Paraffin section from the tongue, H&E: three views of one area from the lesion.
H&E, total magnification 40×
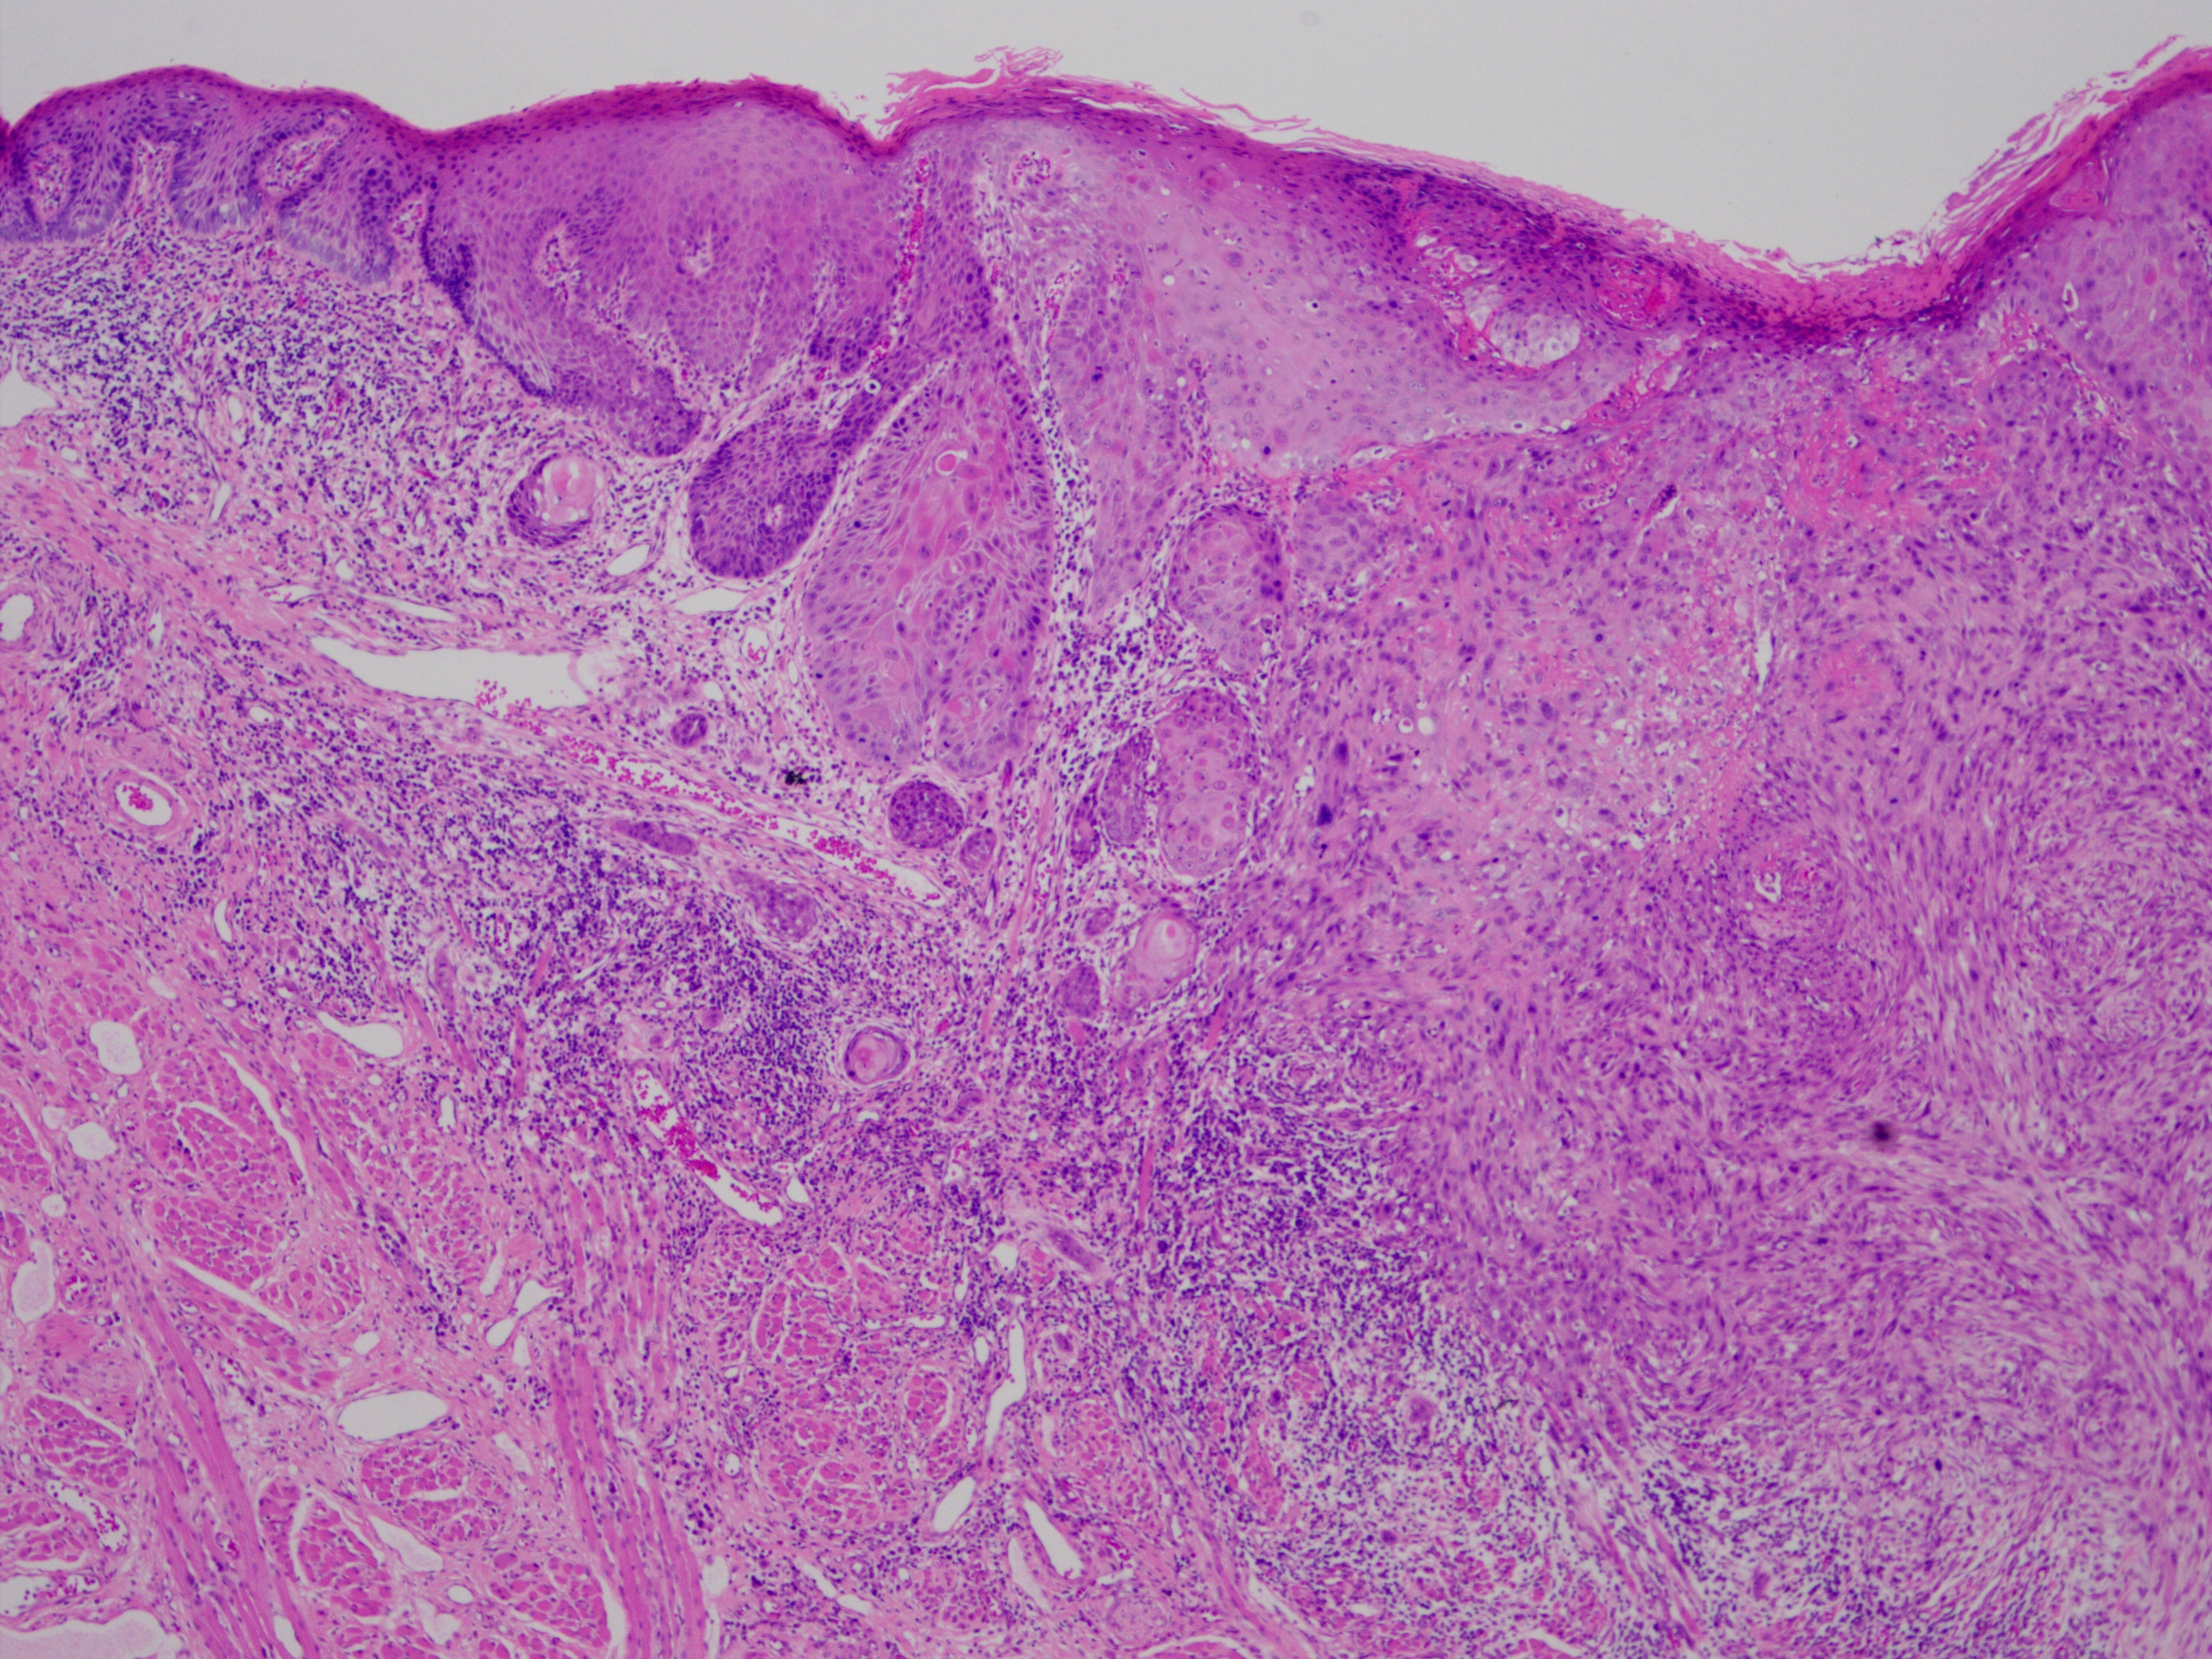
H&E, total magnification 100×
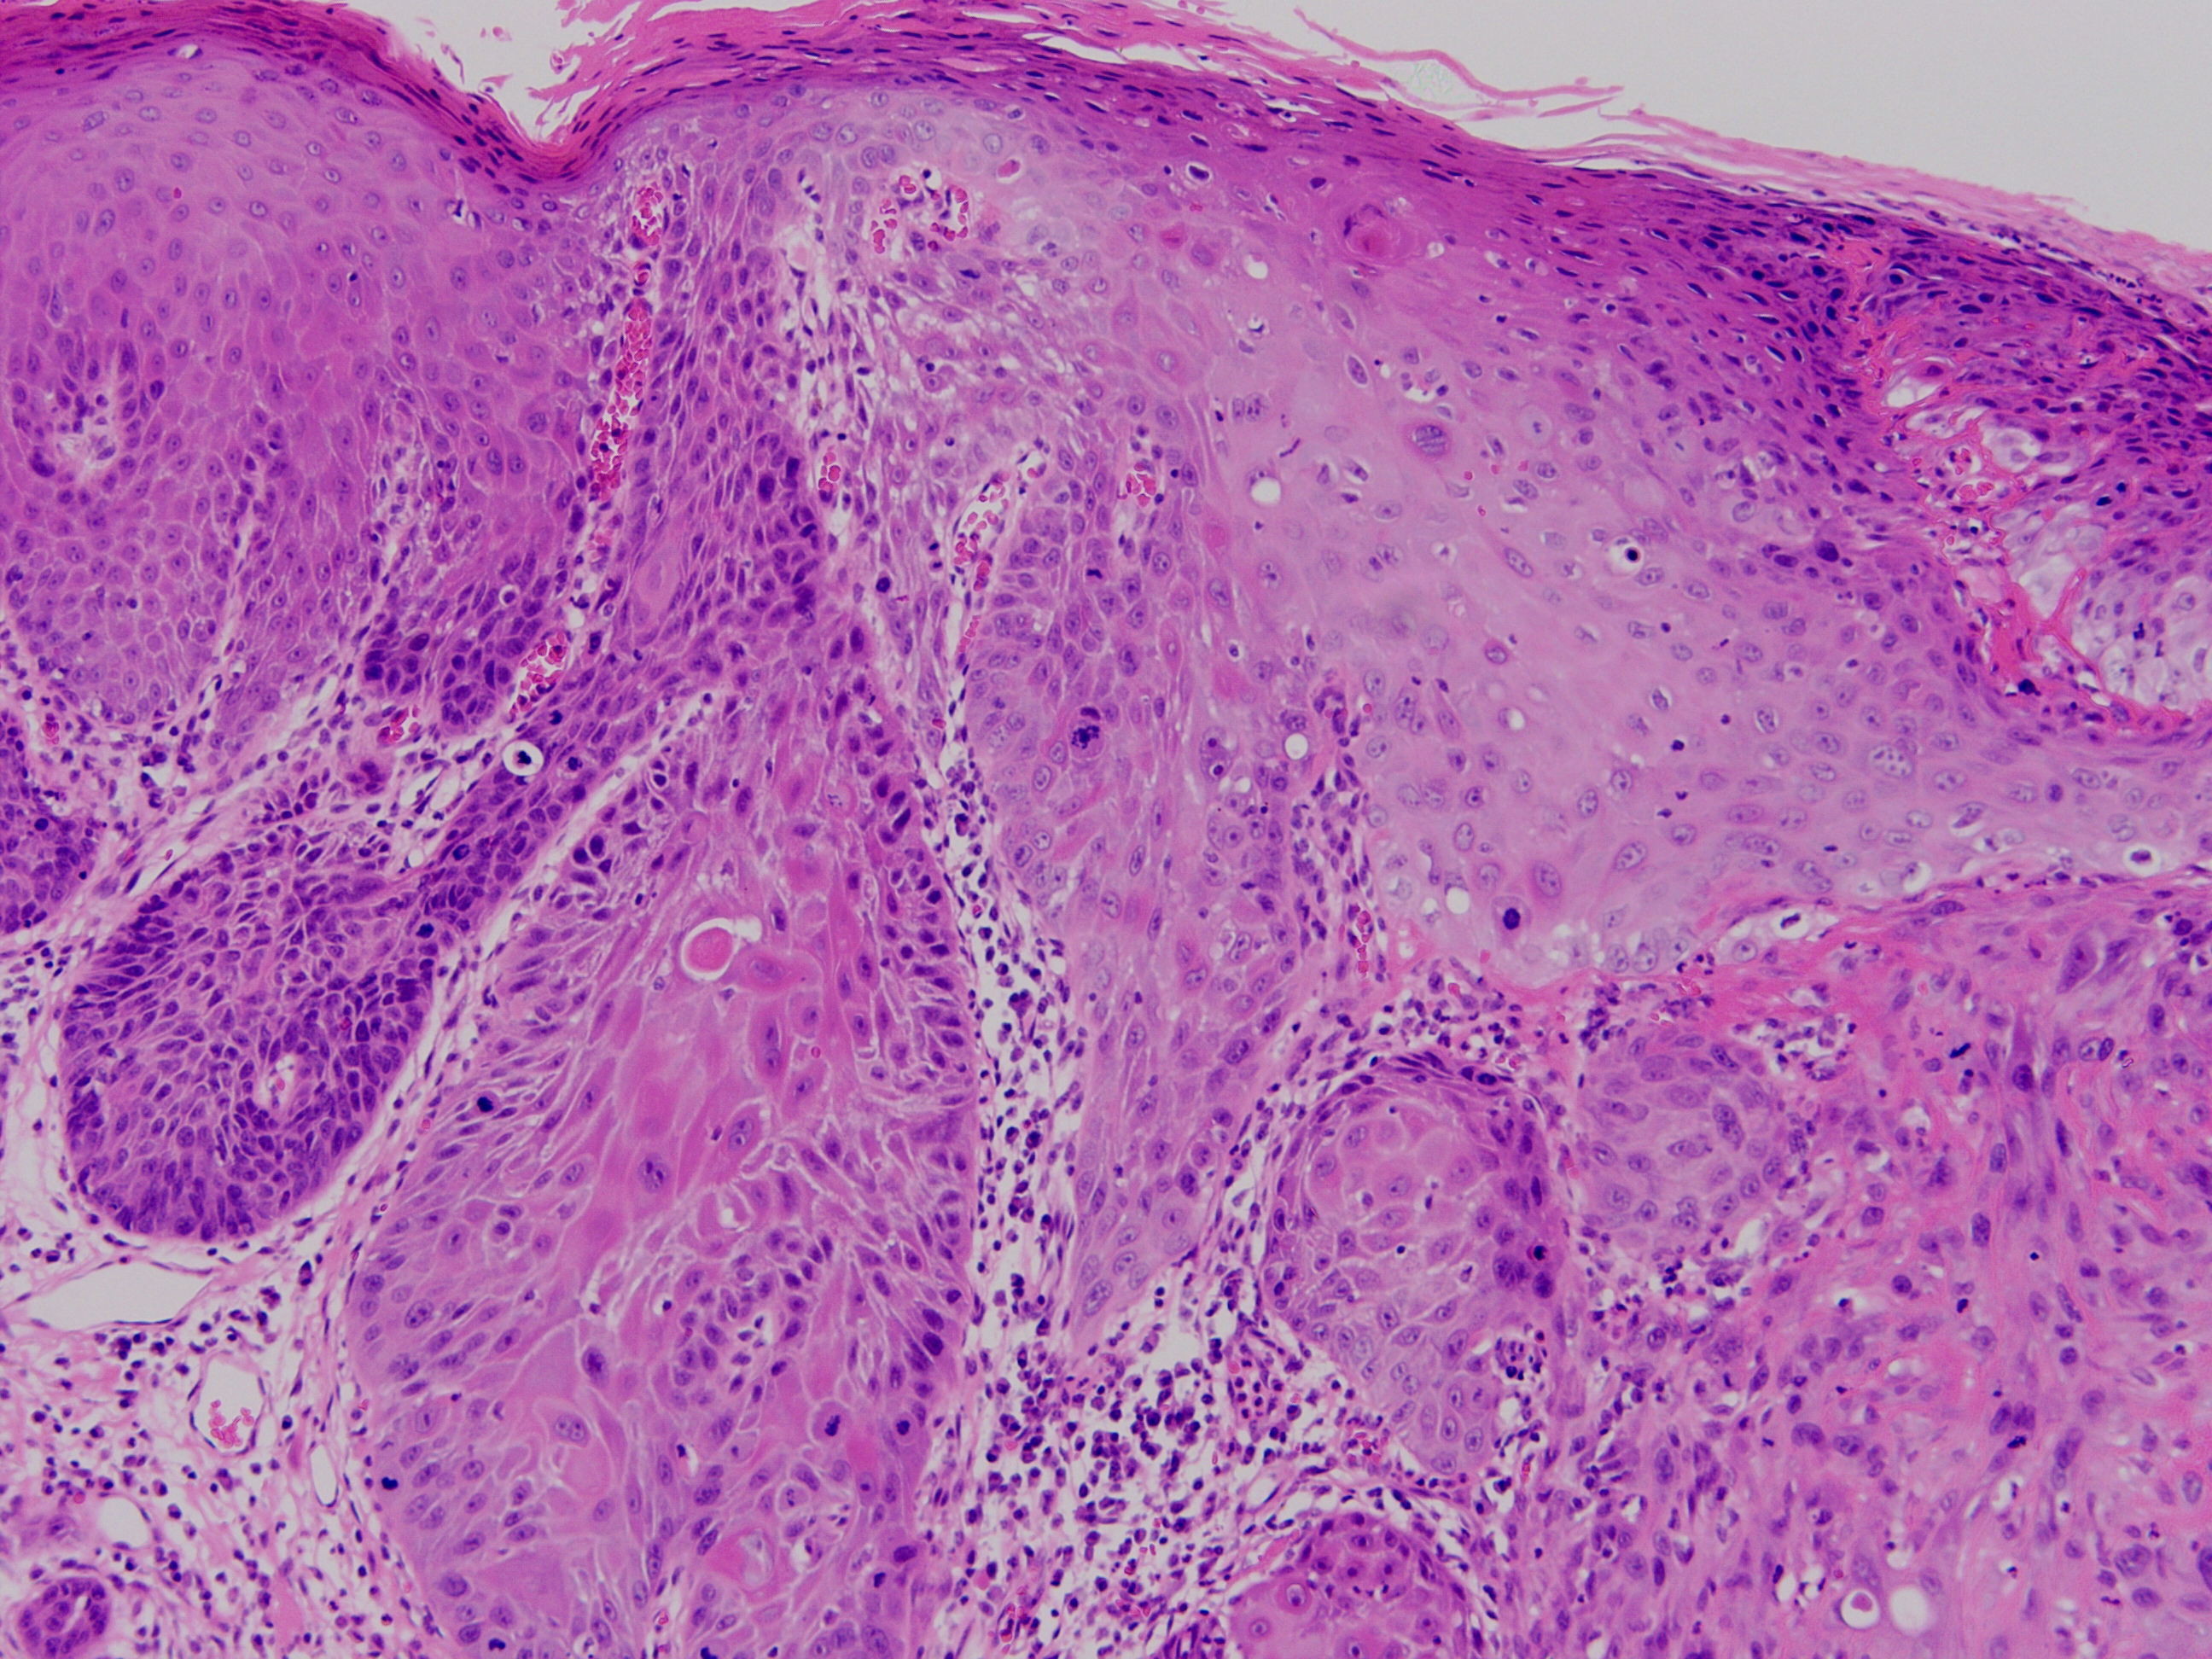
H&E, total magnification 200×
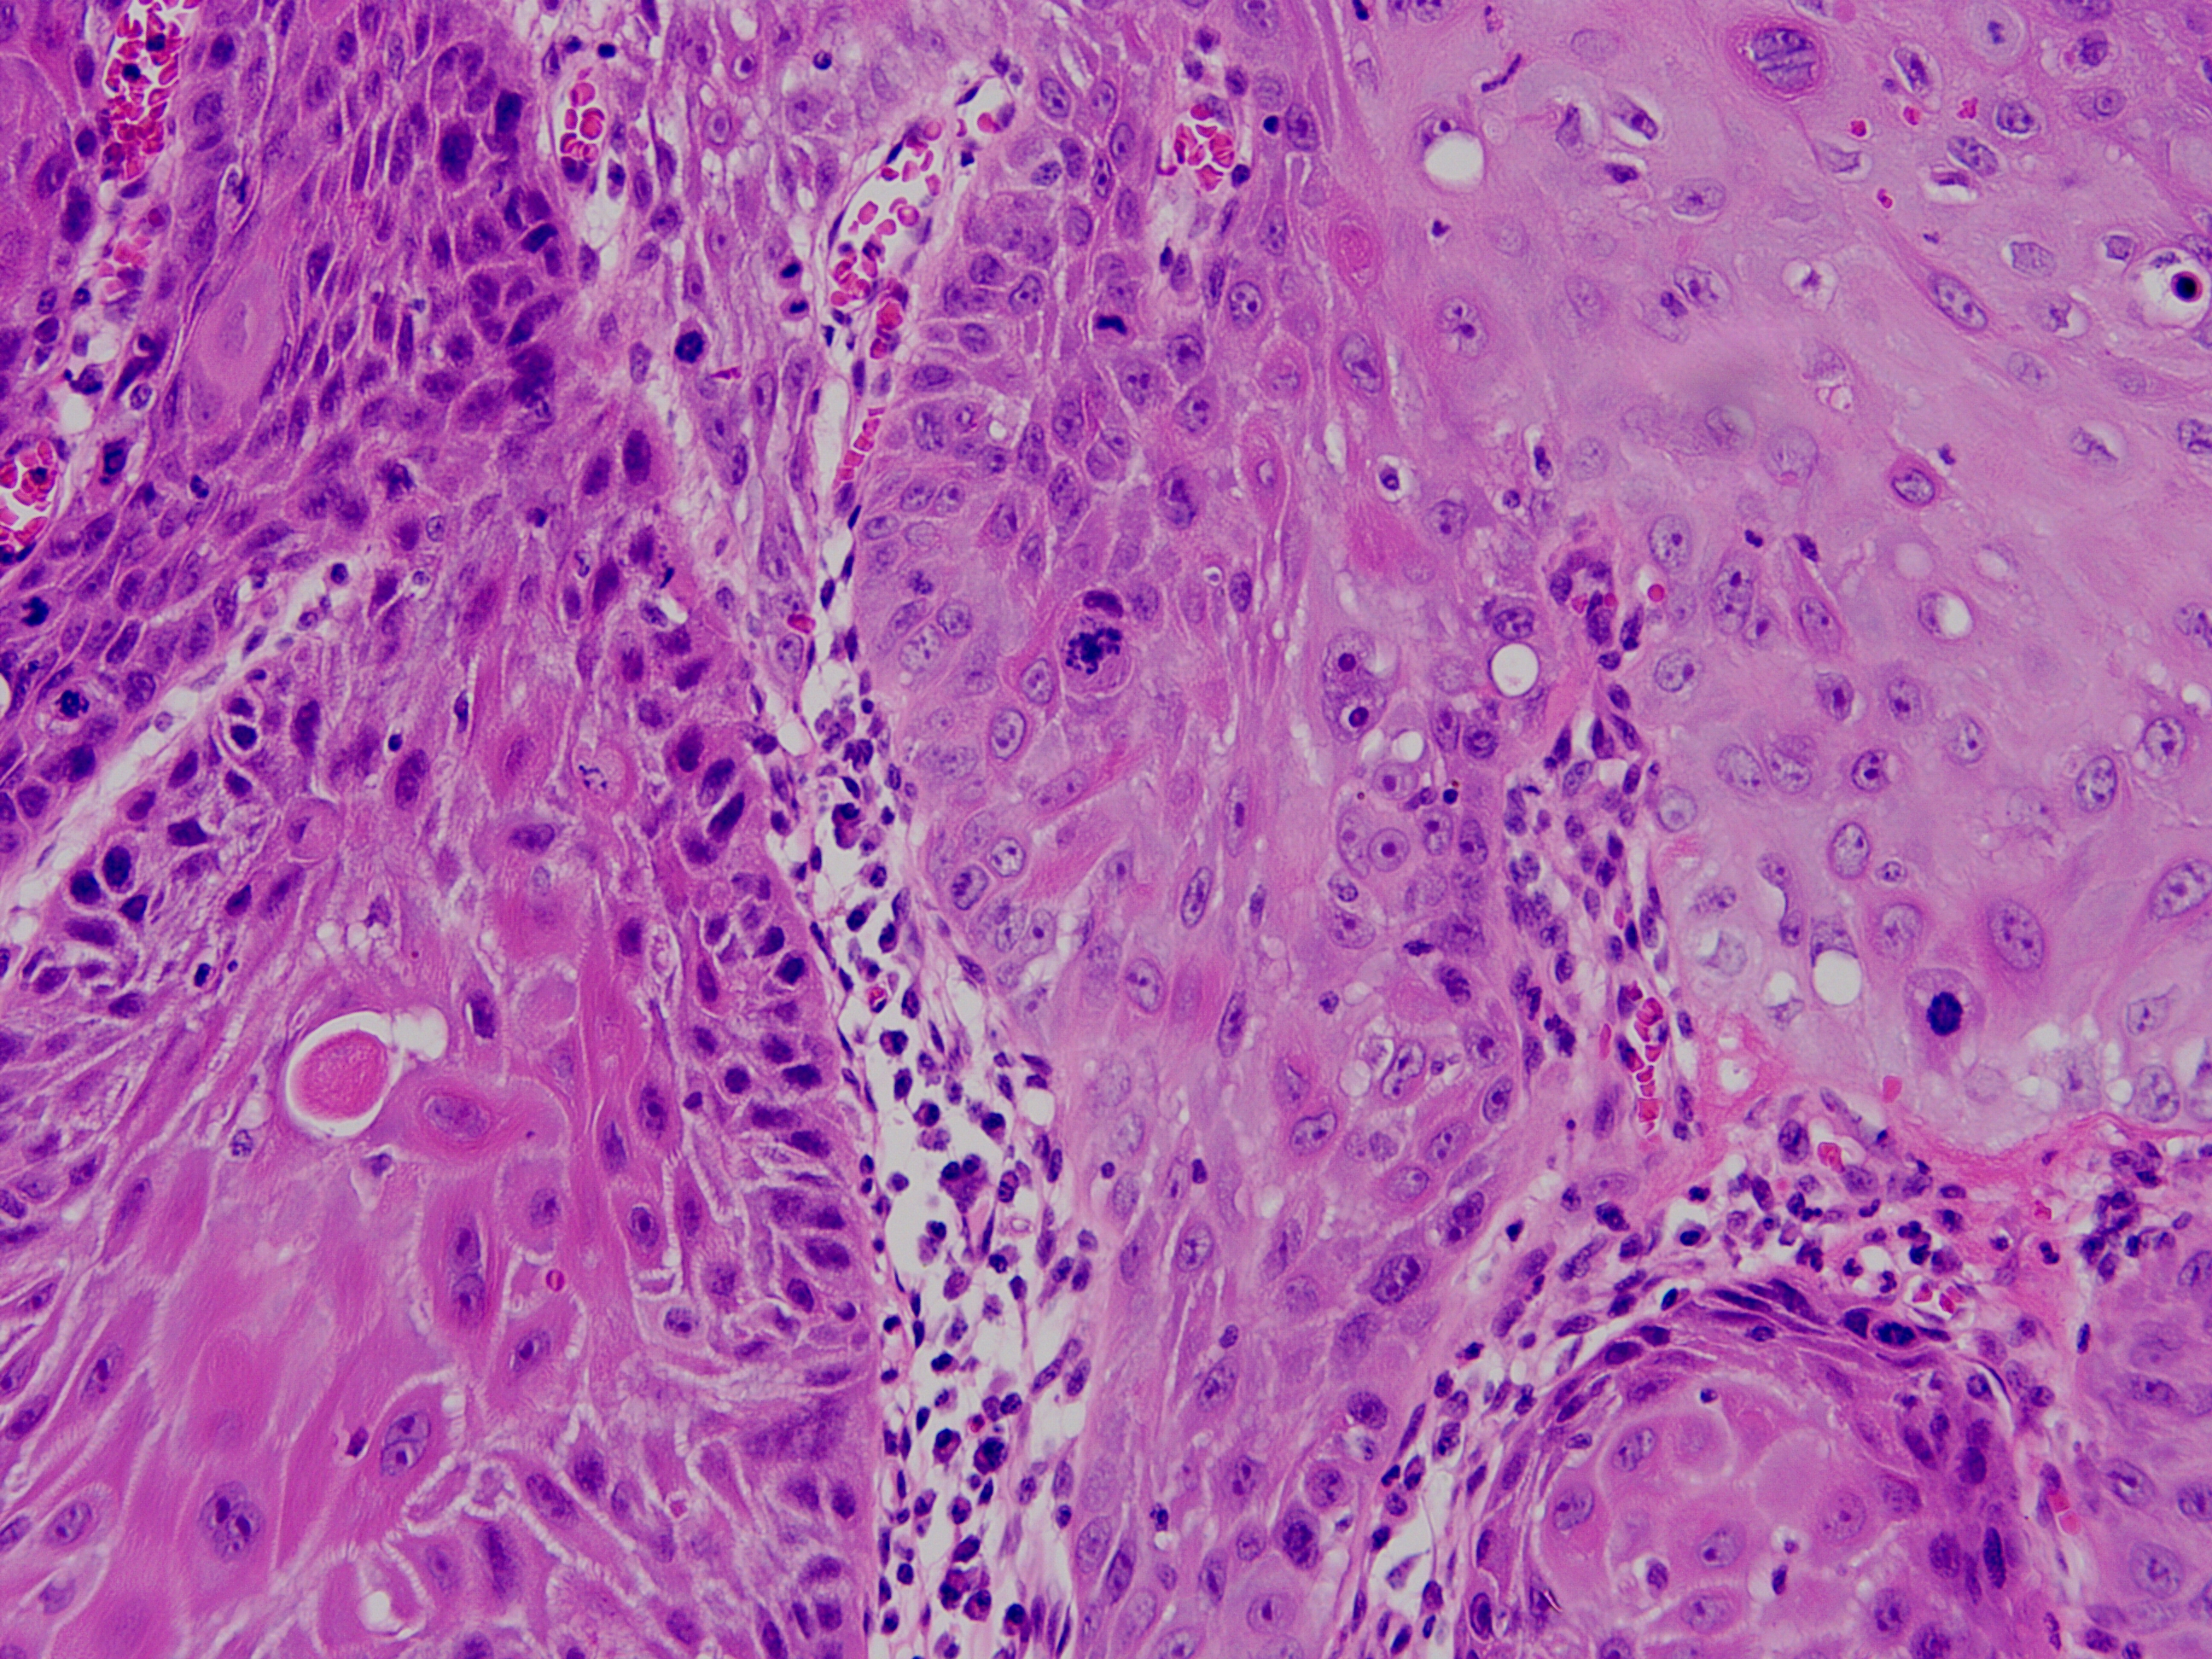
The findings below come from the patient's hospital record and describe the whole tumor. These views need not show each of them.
The tumor was diagnosed as poorly differentiated squamous cell carcinoma (G3). The record shows no vascular invasion, perineural invasion or metastasis to head and neck lymph nodes. The surgical margin was recorded as negative.